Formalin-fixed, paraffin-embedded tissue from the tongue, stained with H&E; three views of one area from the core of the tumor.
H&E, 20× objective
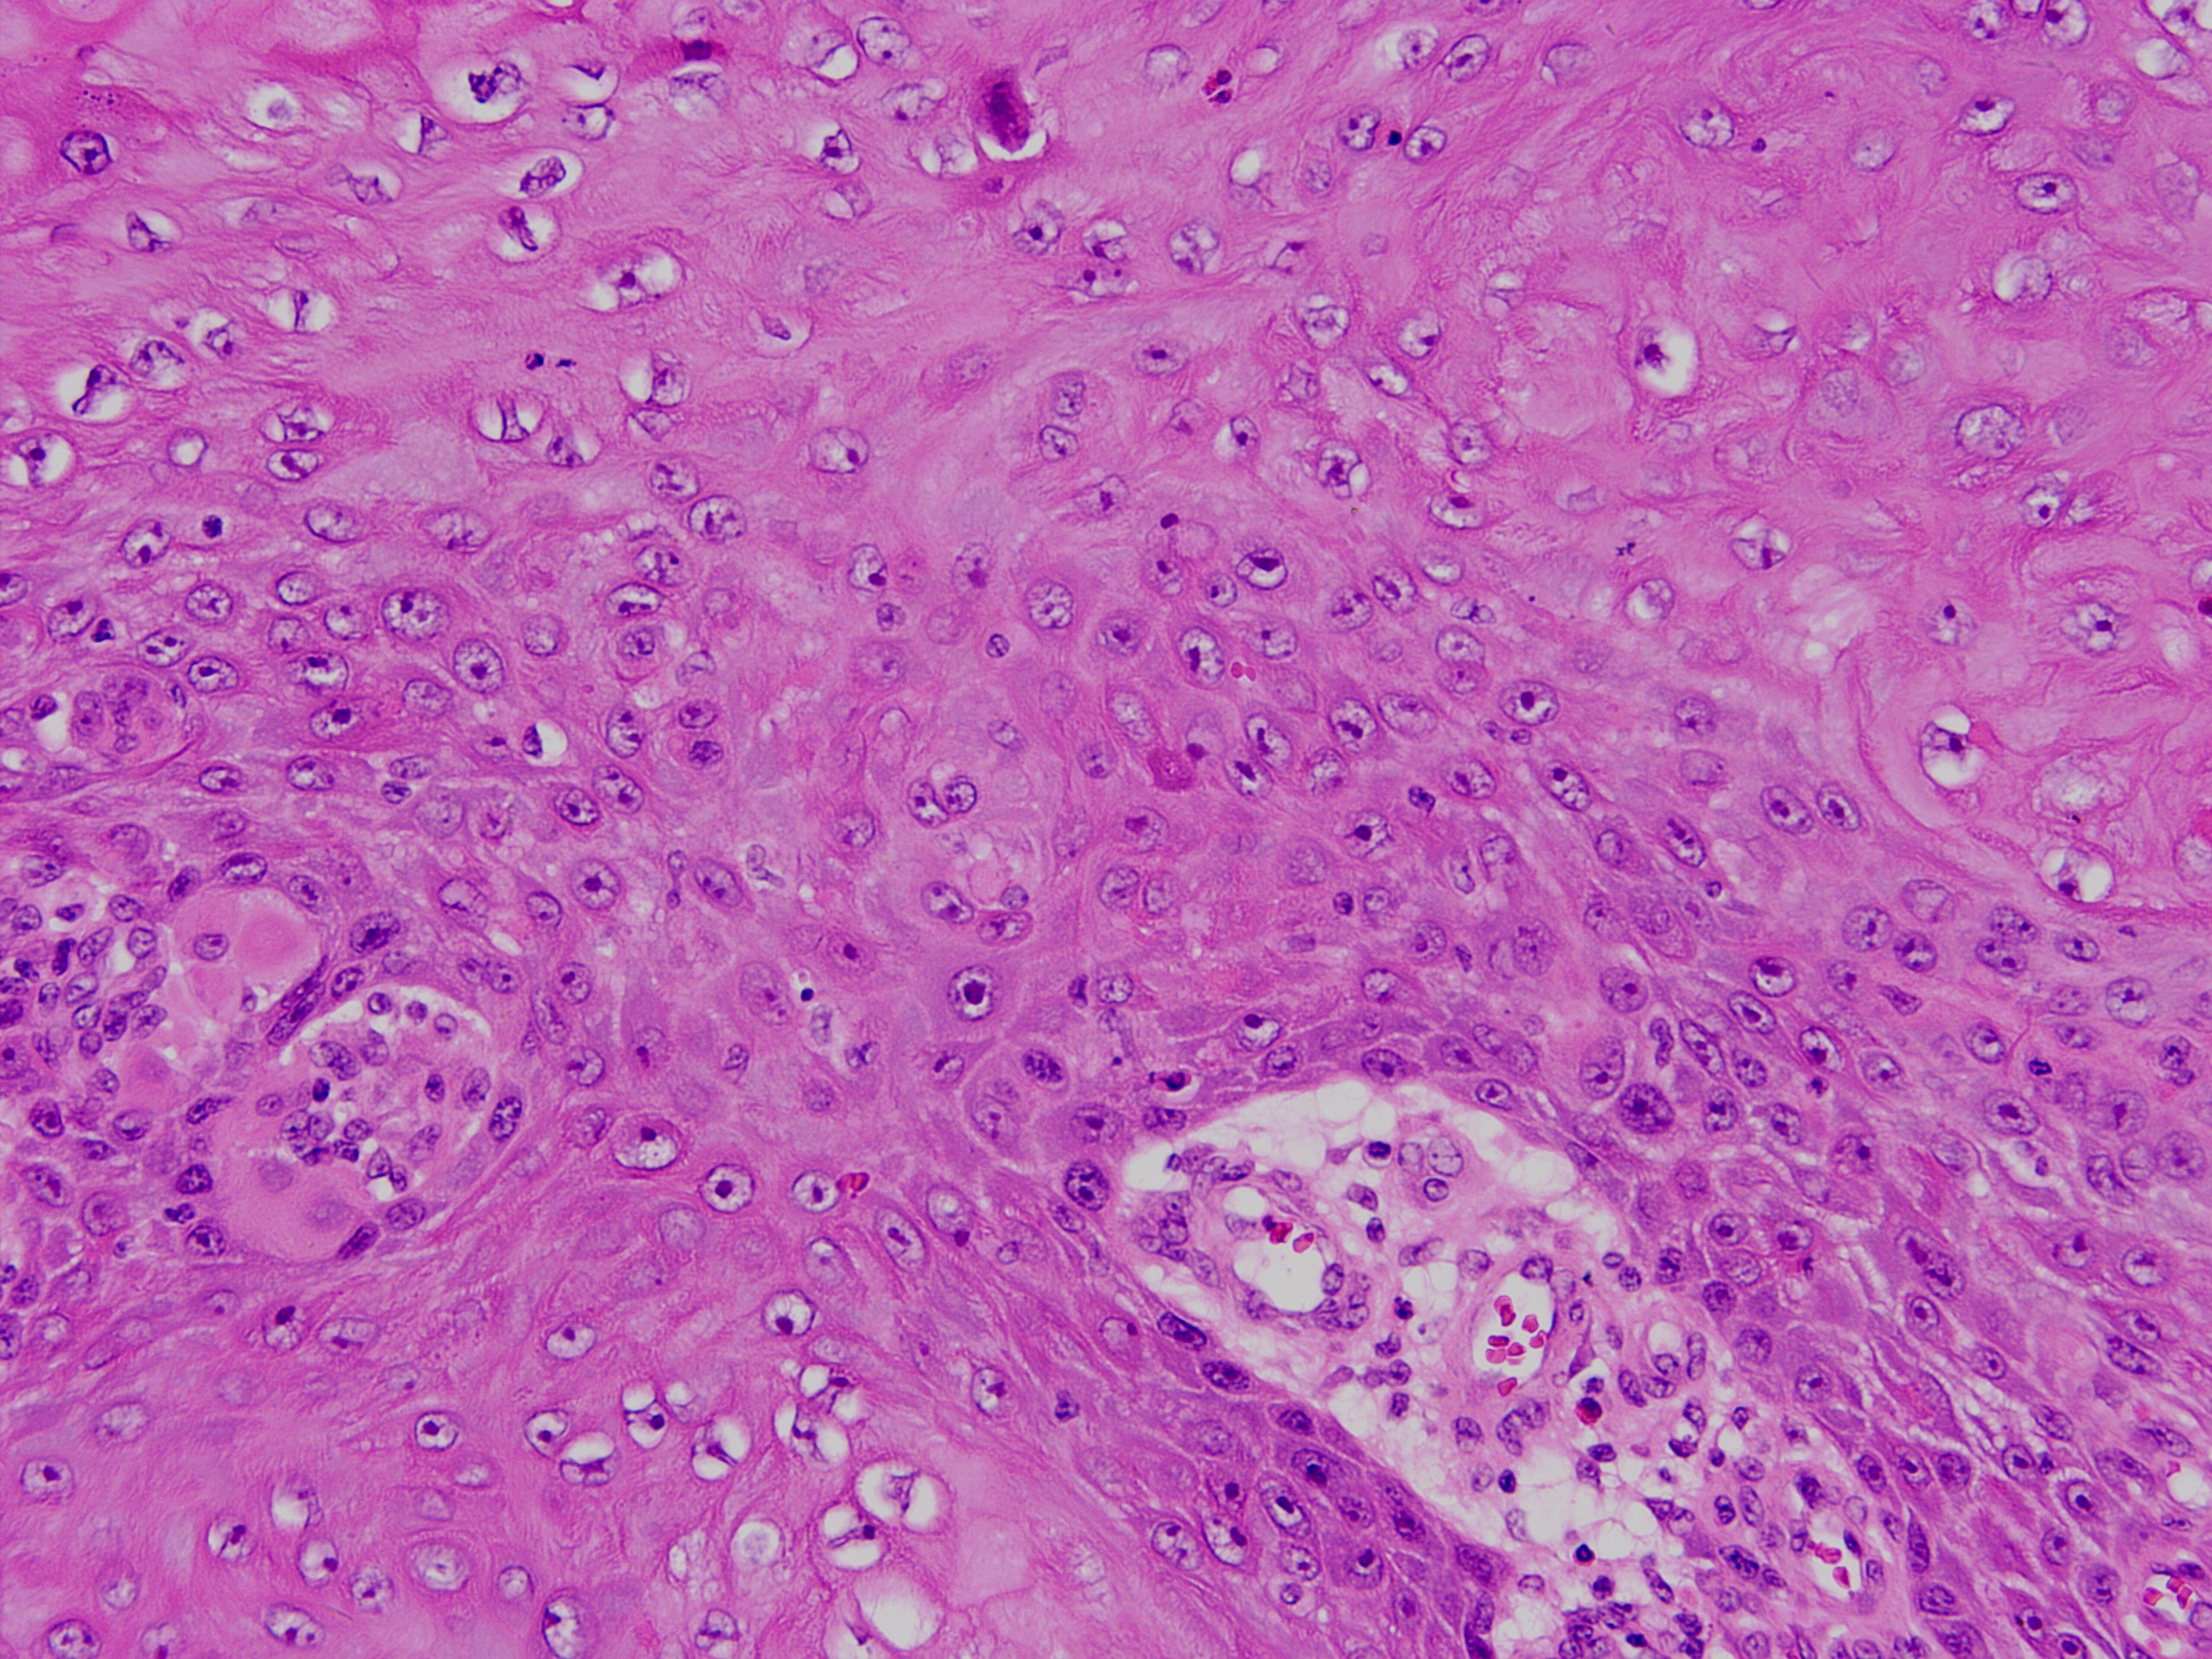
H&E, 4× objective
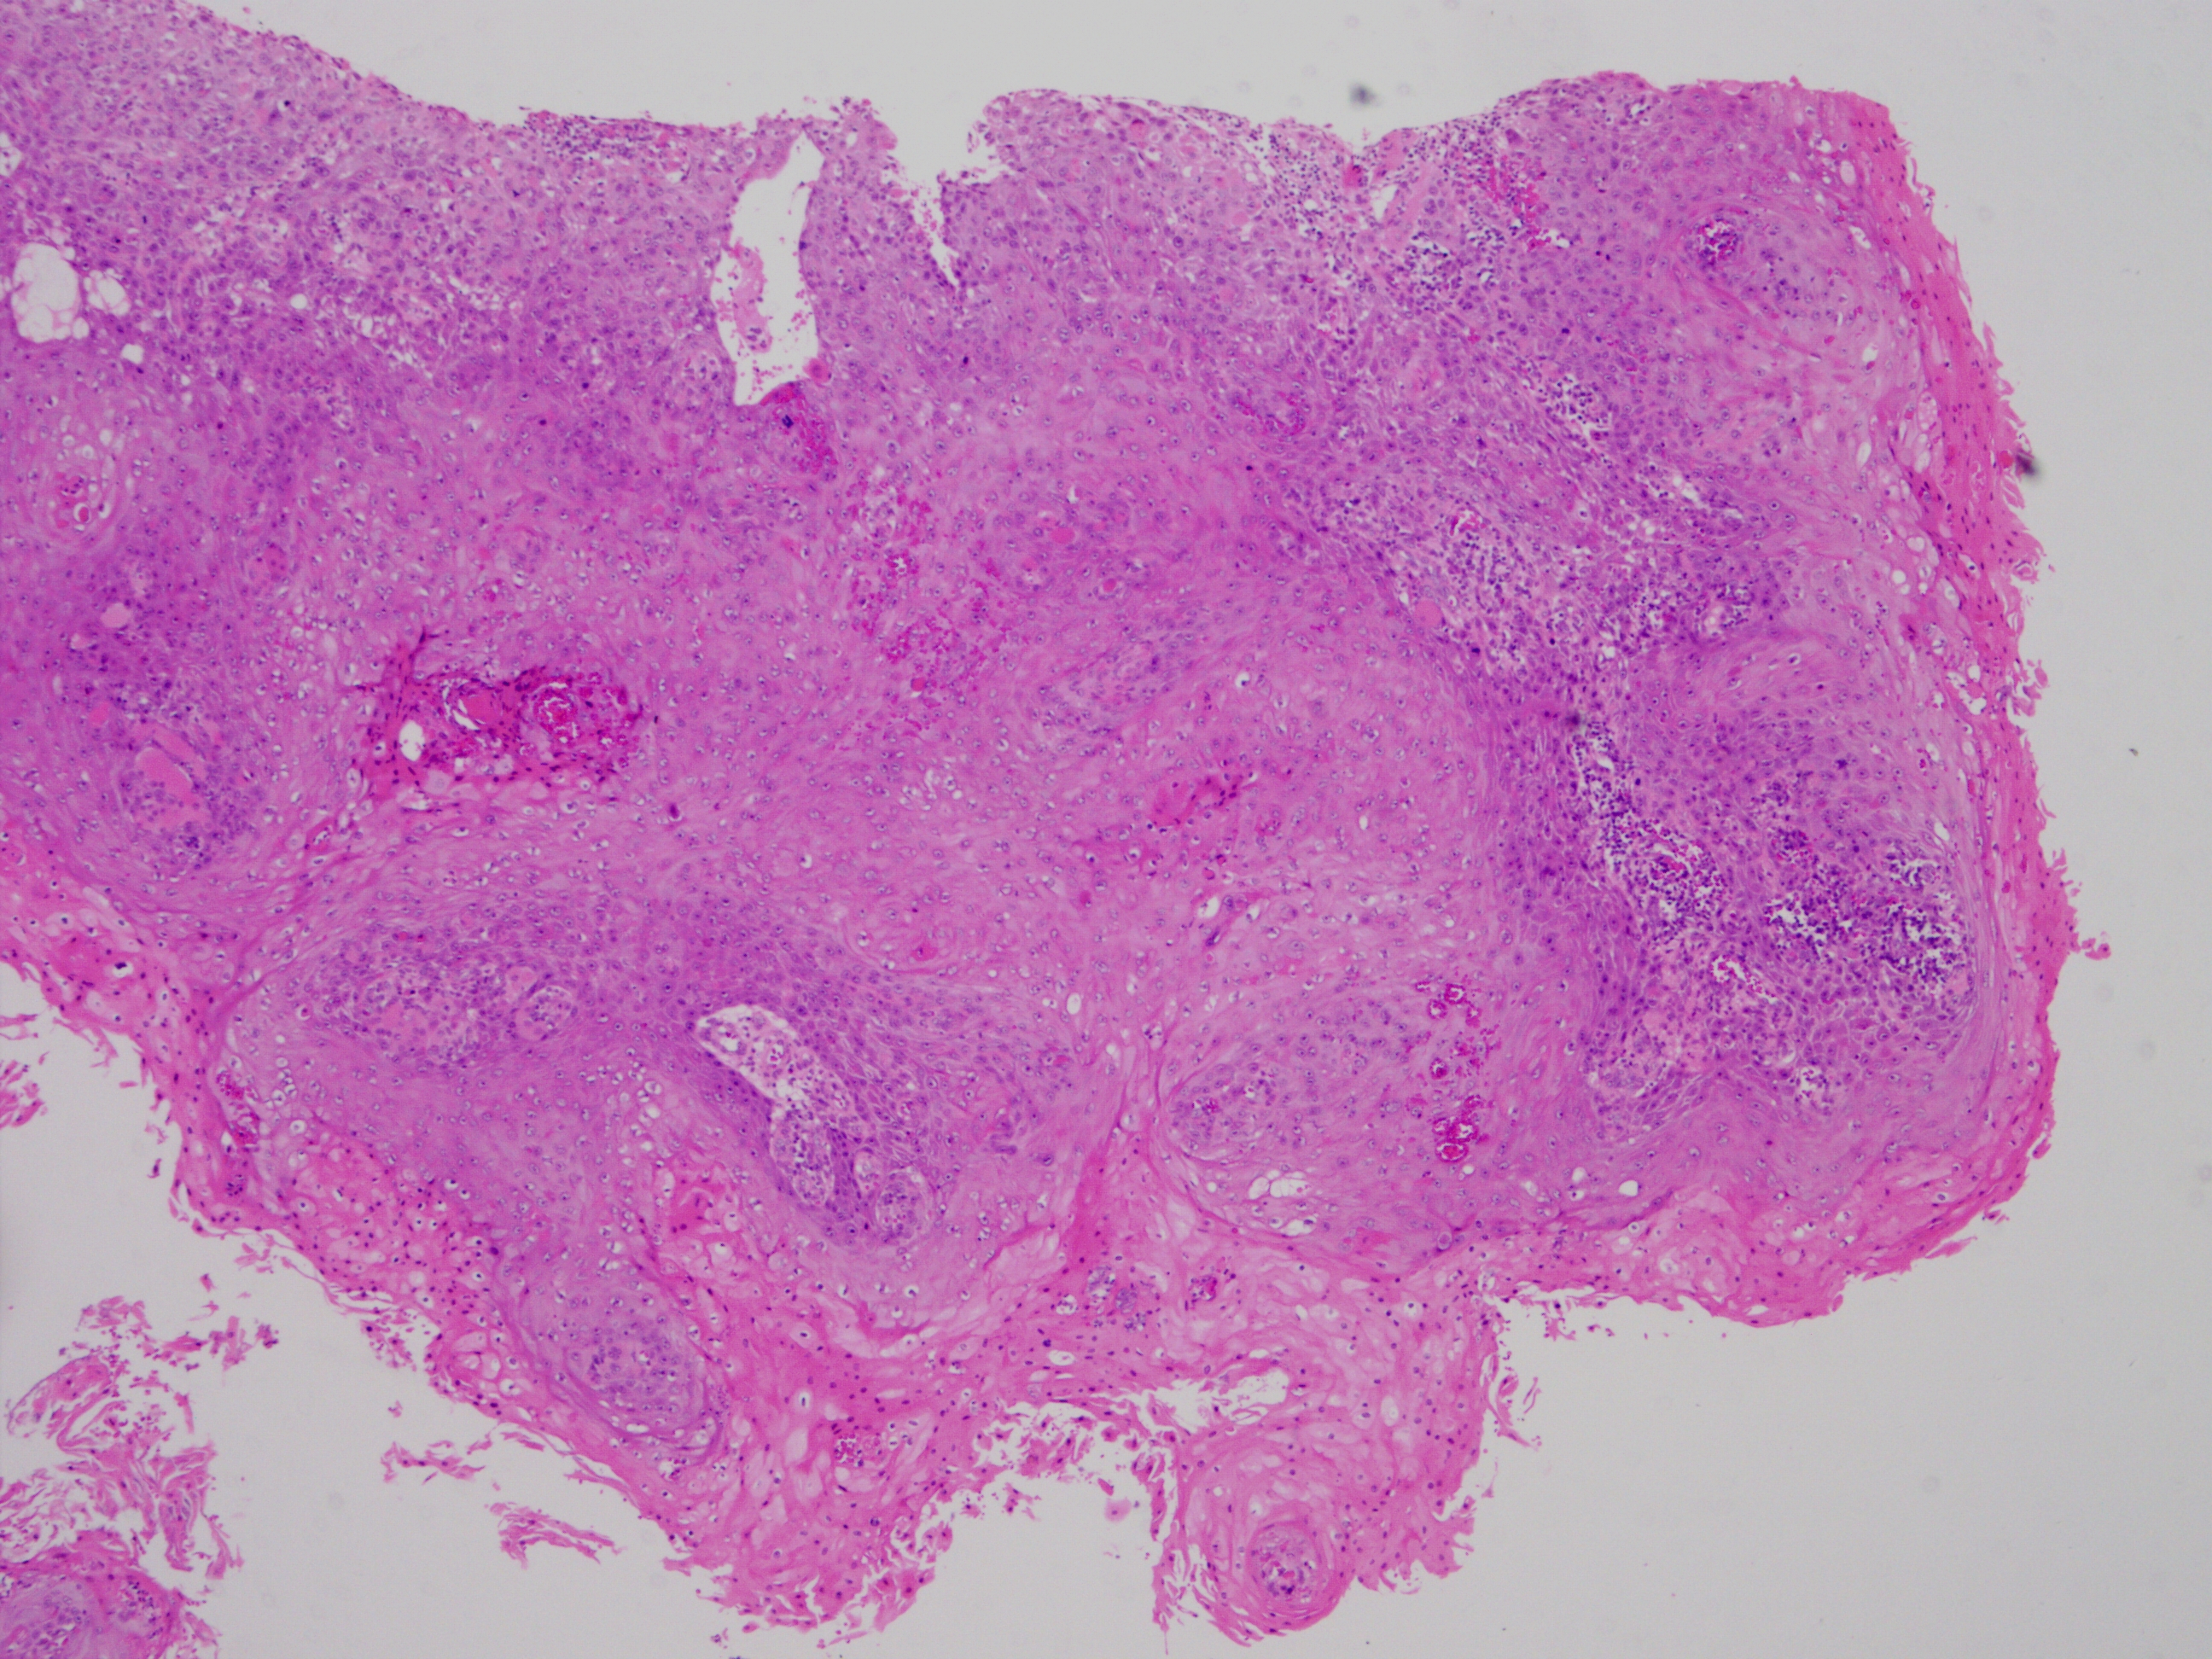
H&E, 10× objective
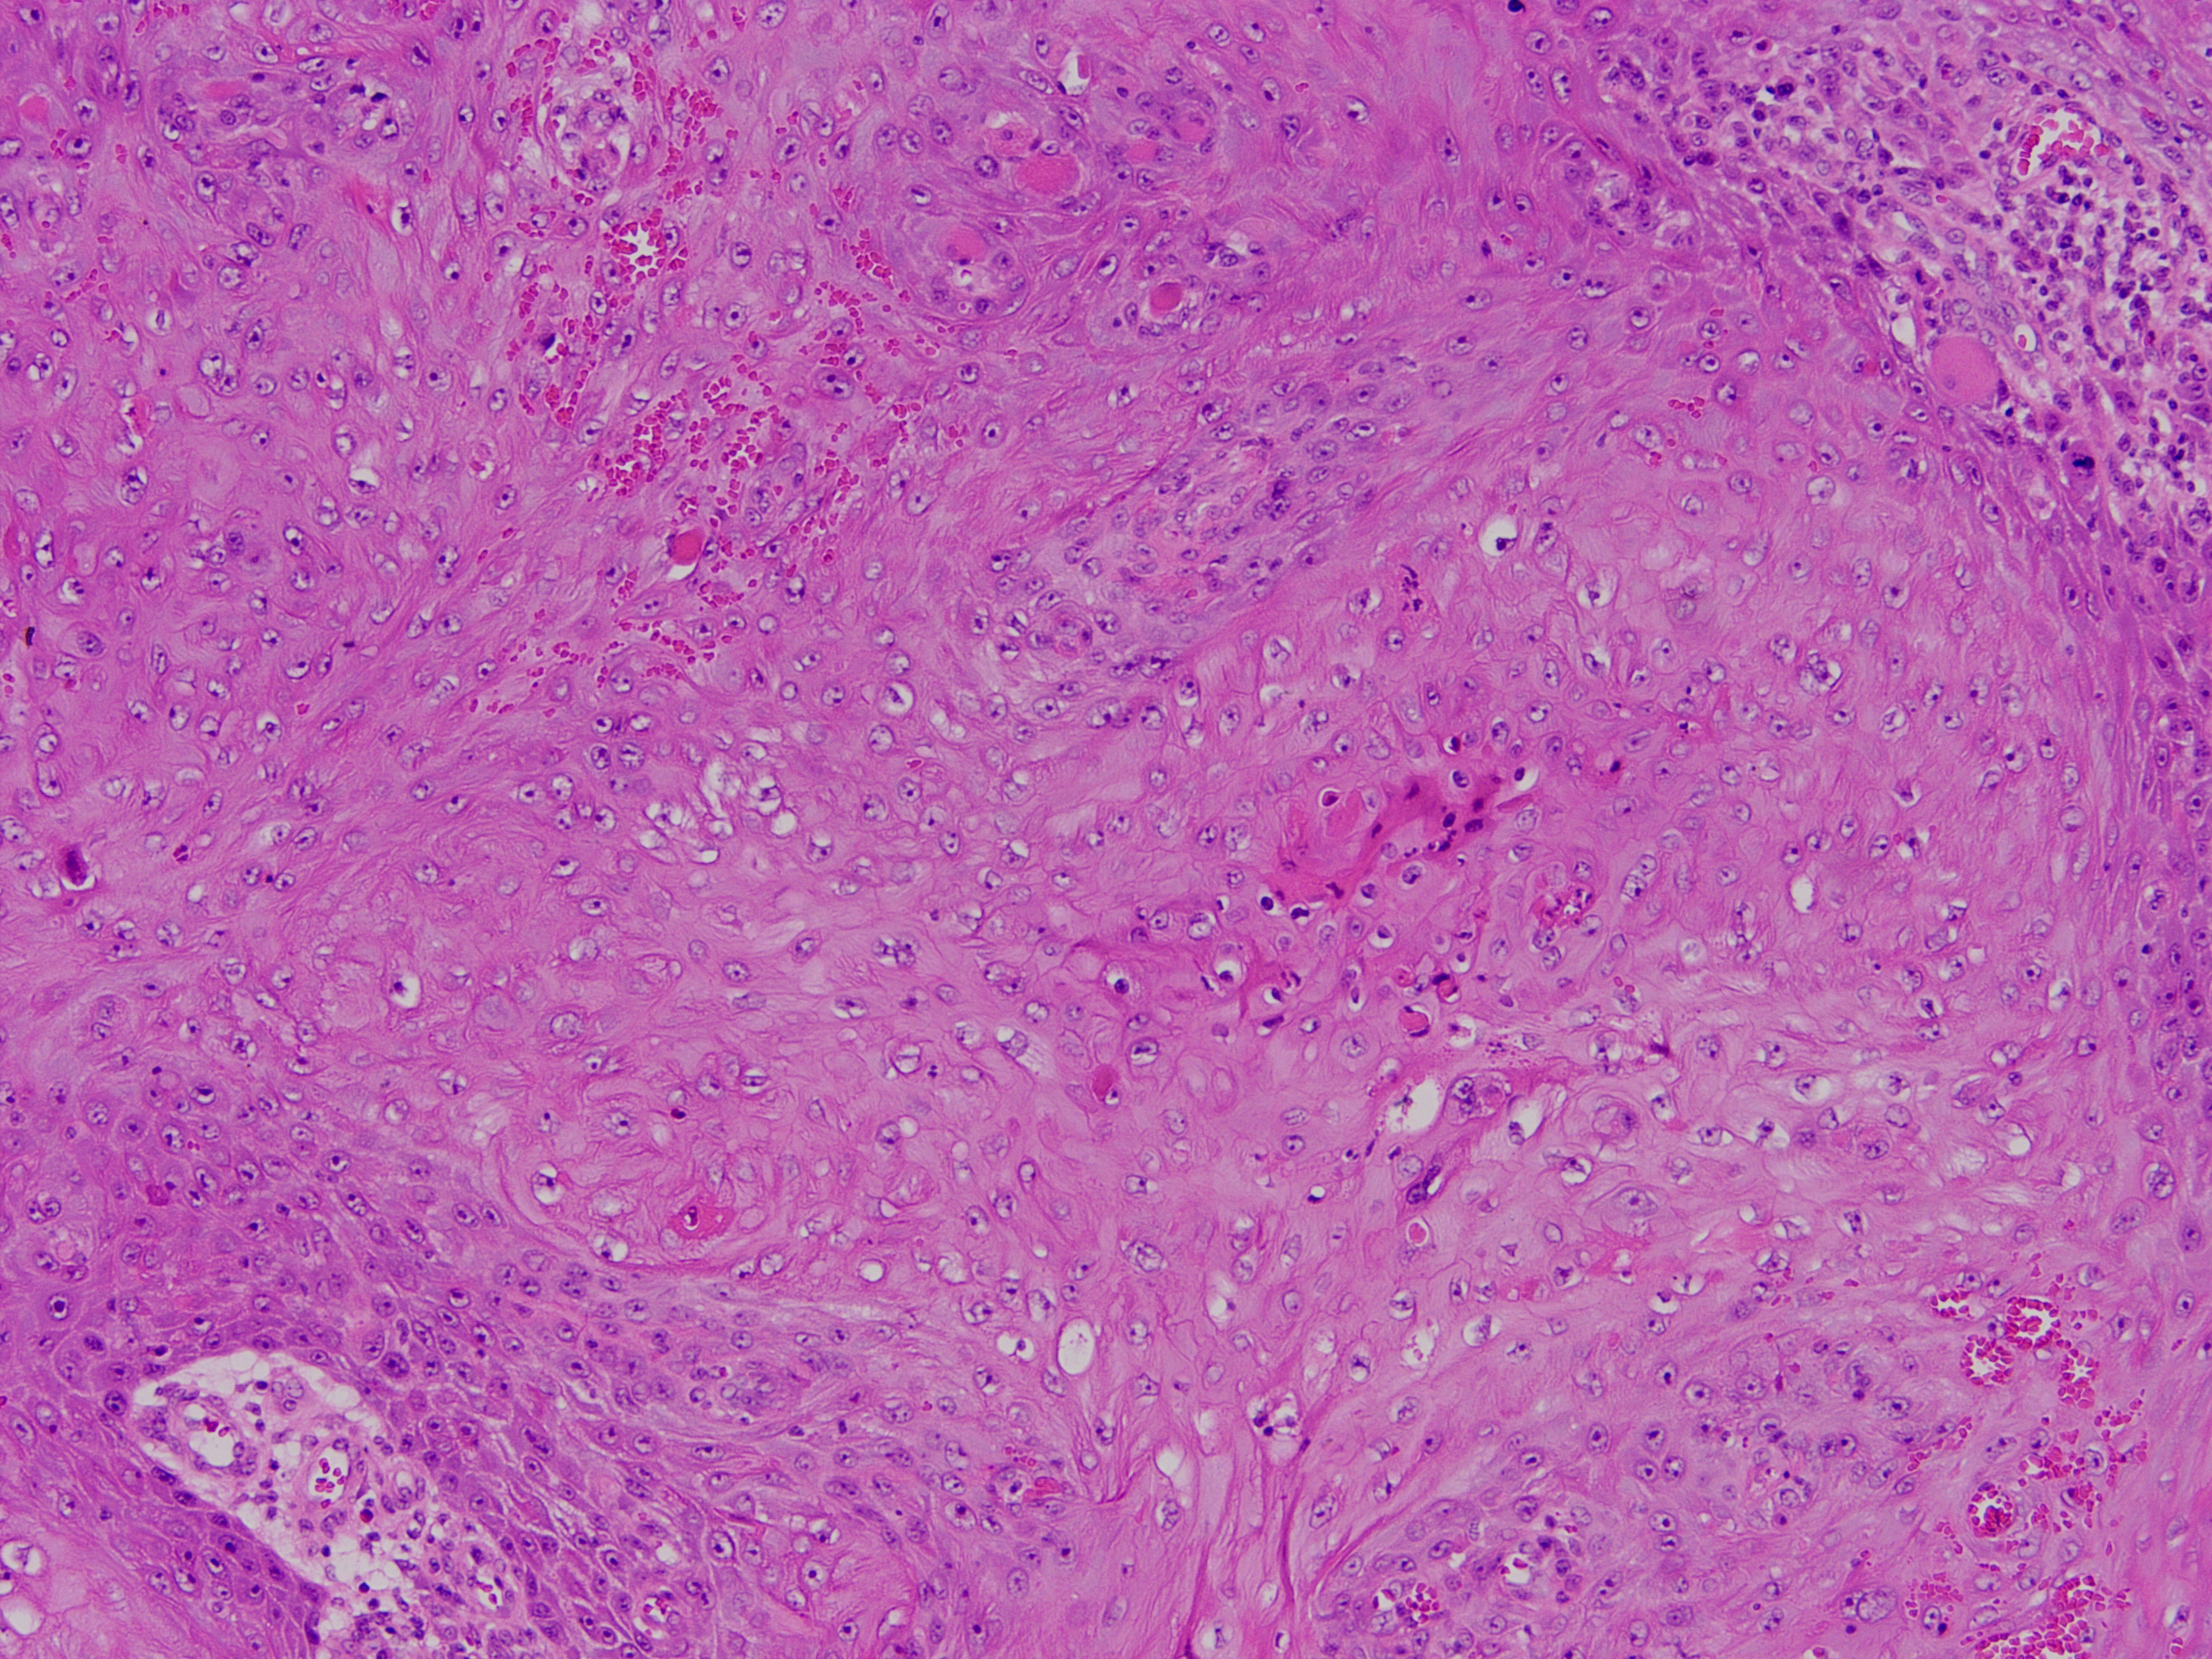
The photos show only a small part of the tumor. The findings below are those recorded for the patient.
Pathology gave a diagnosis of well differentiated squamous cell carcinoma of the tongue. There is no record of perineural invasion (PNI), vascular invasion or lymph node metastasis. The surgical margin was recorded as negative.